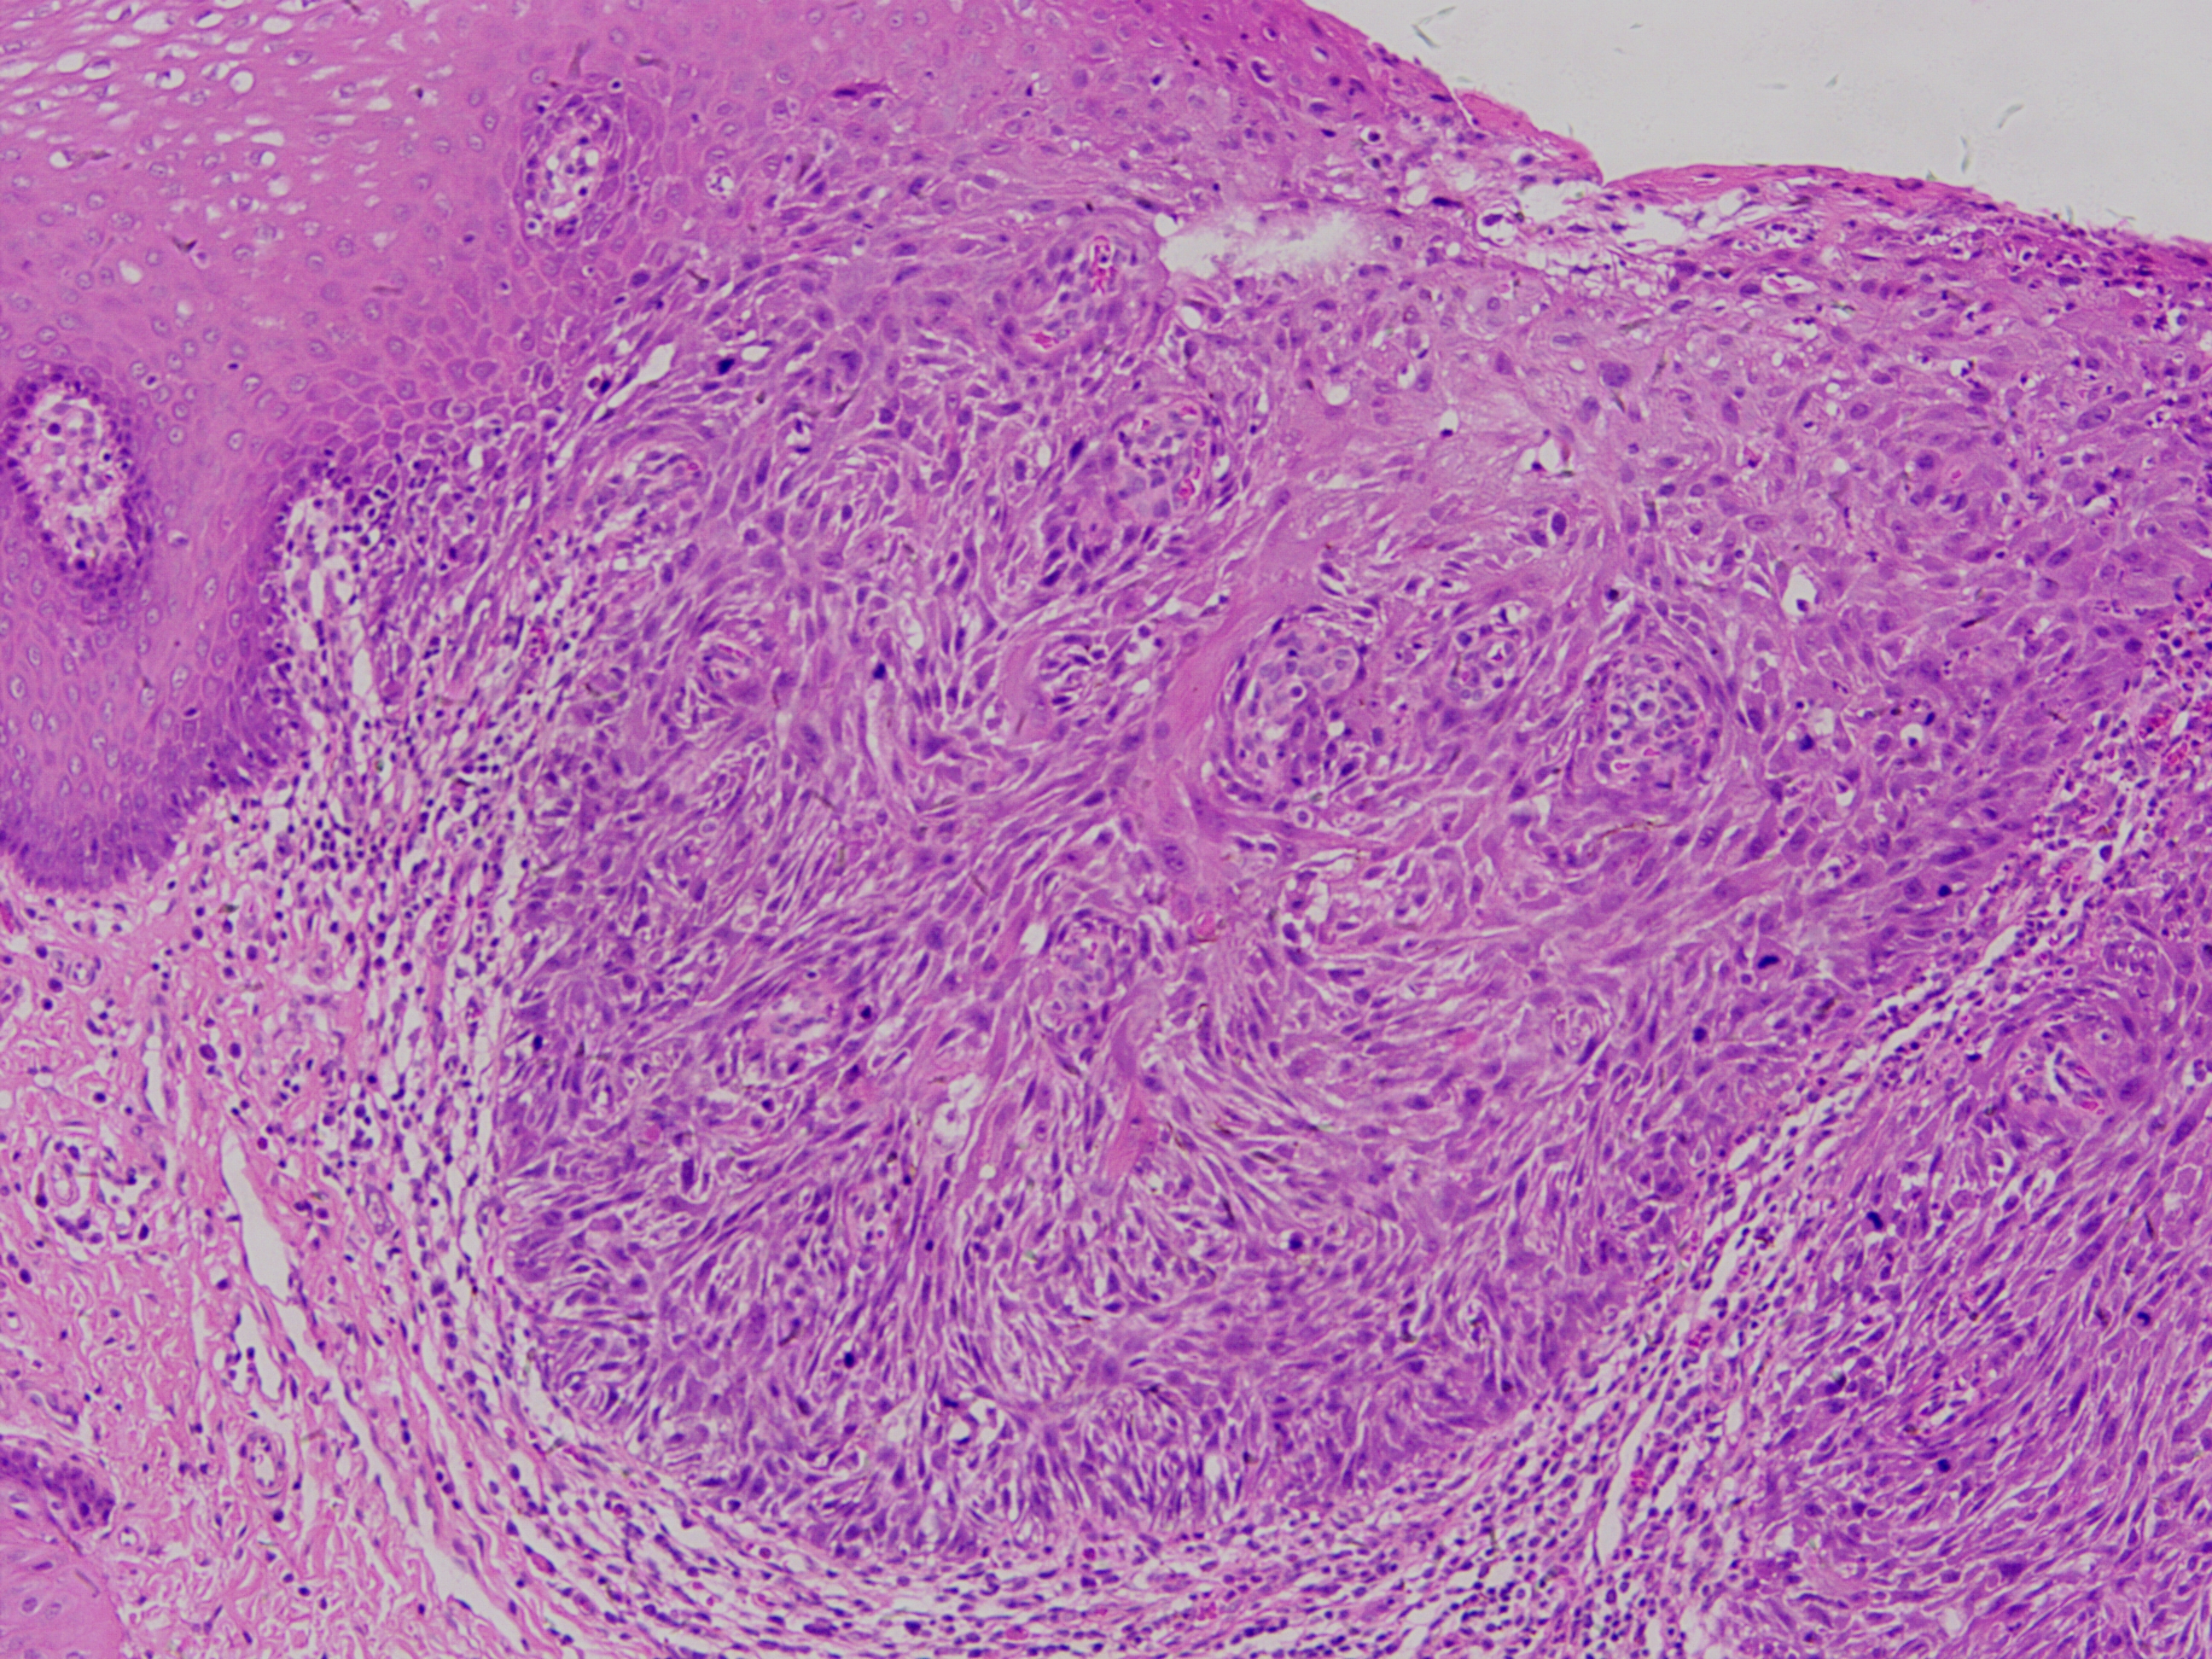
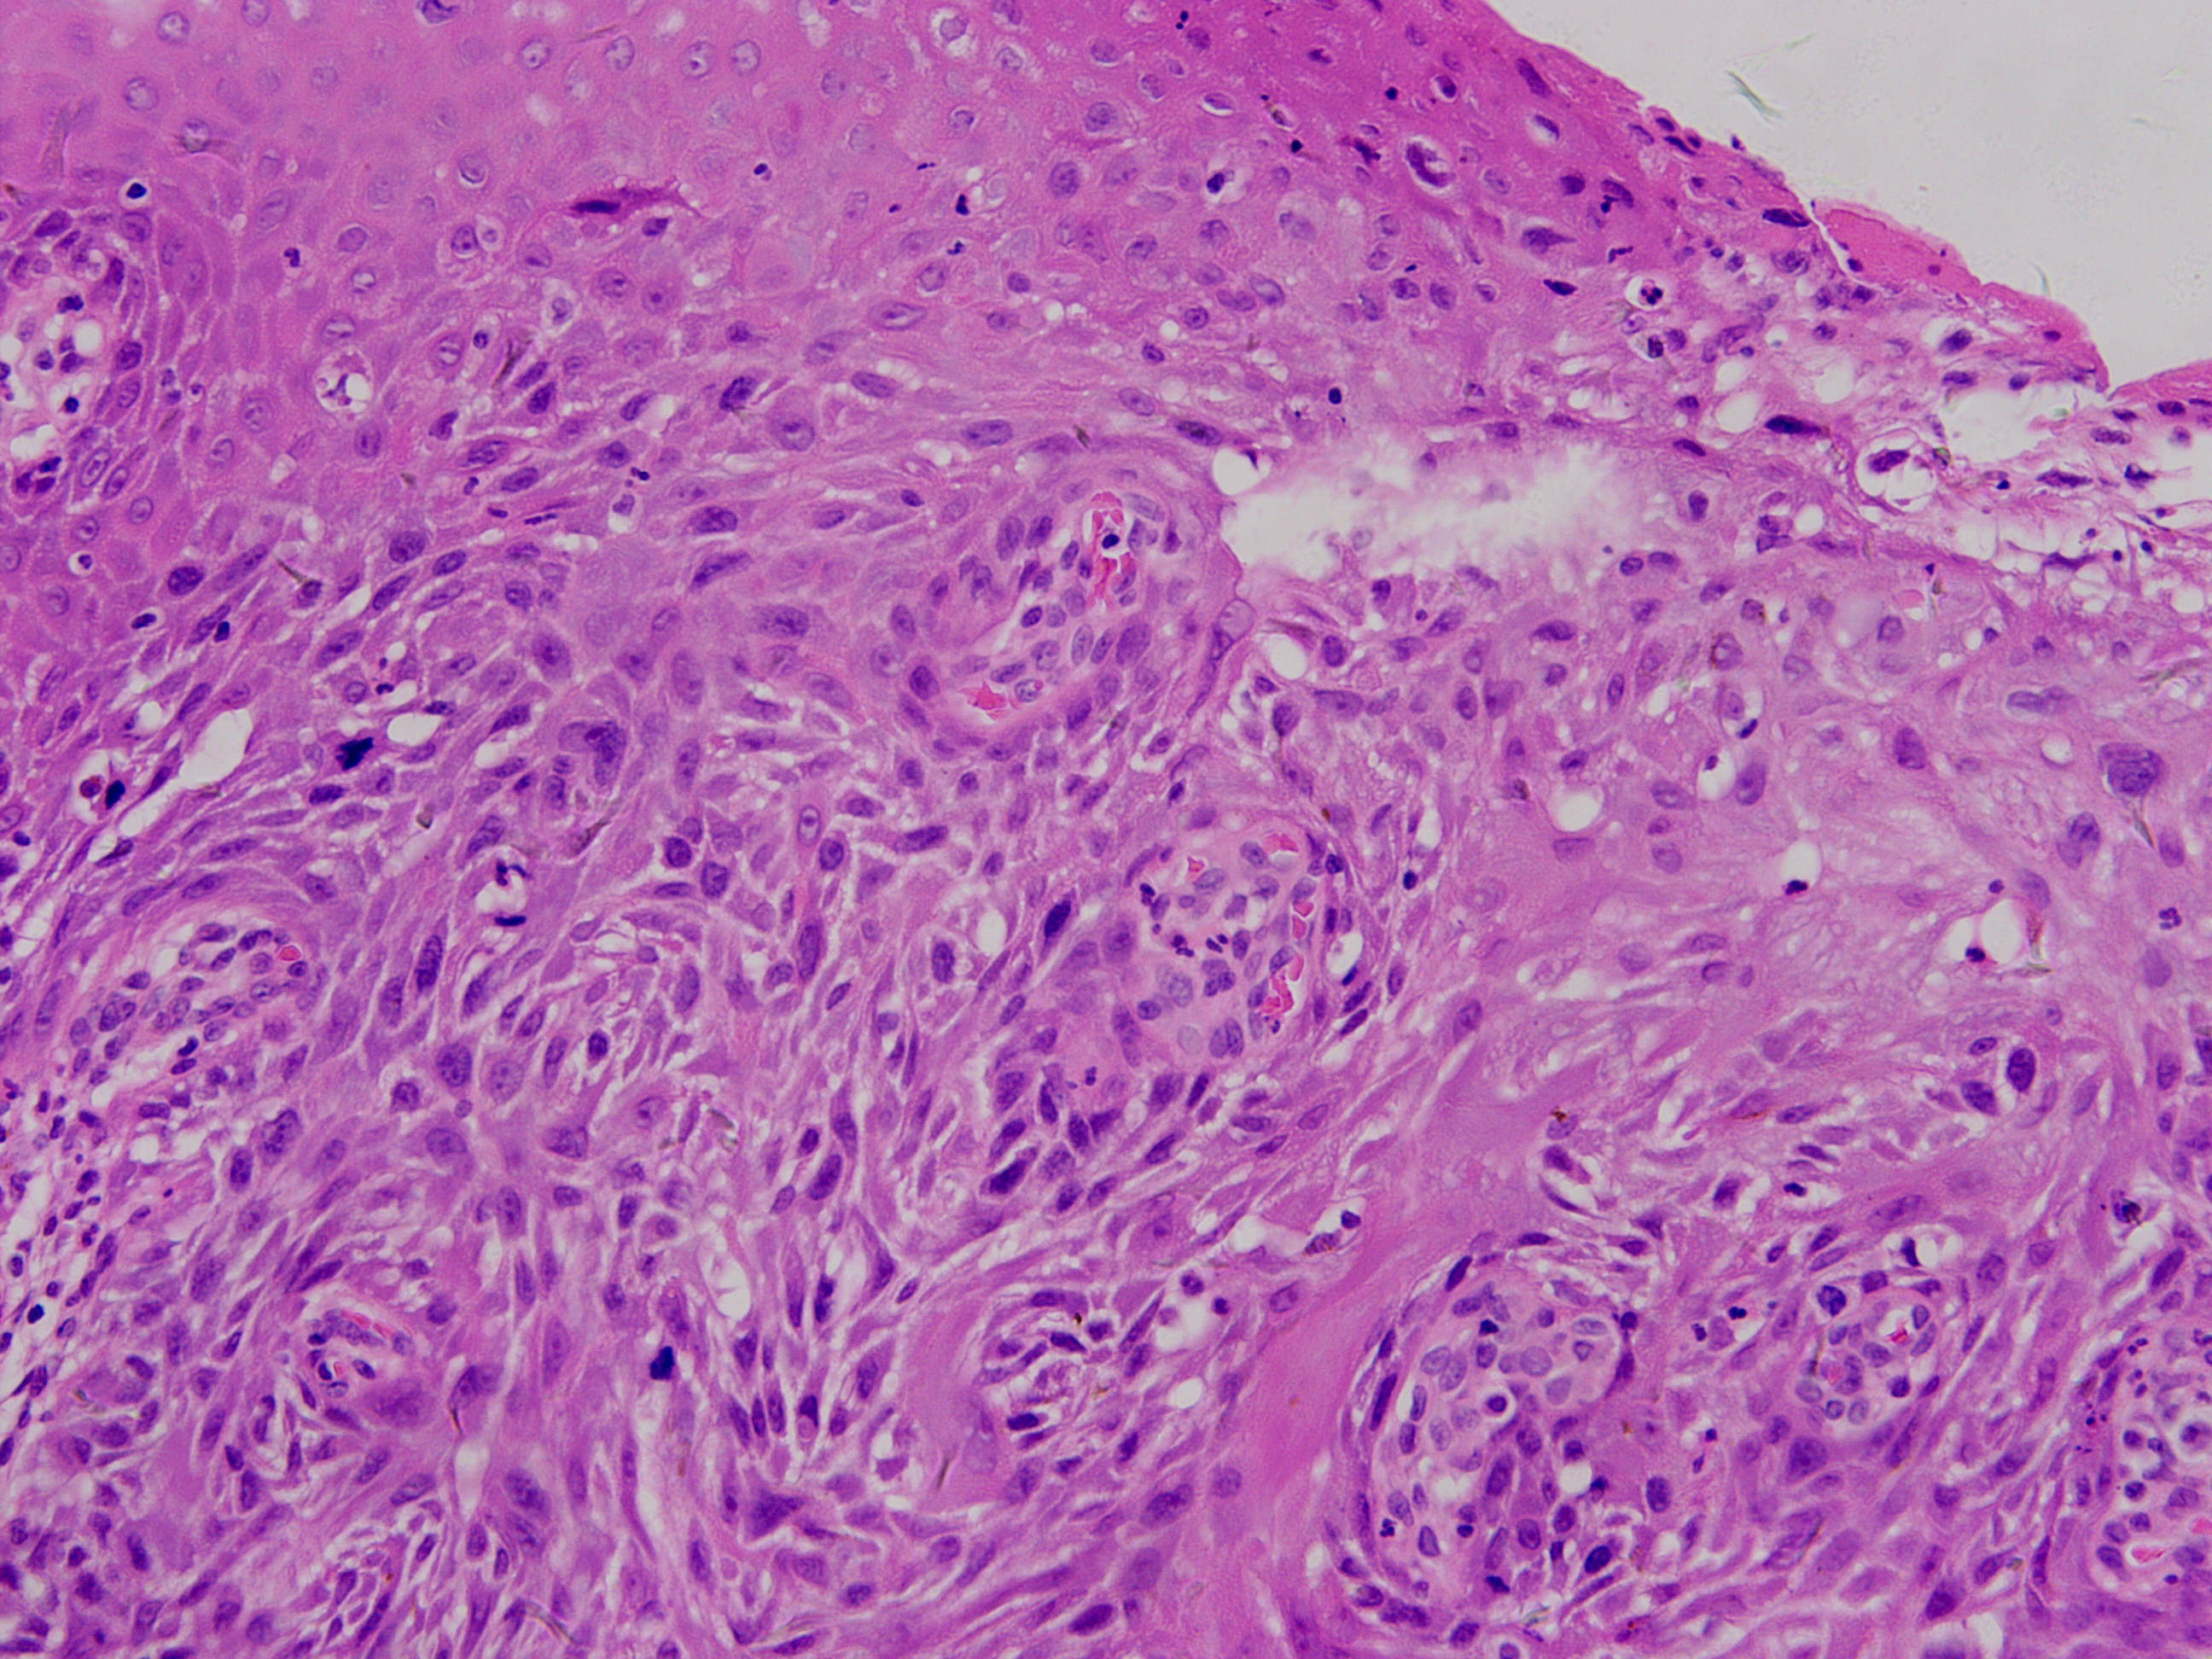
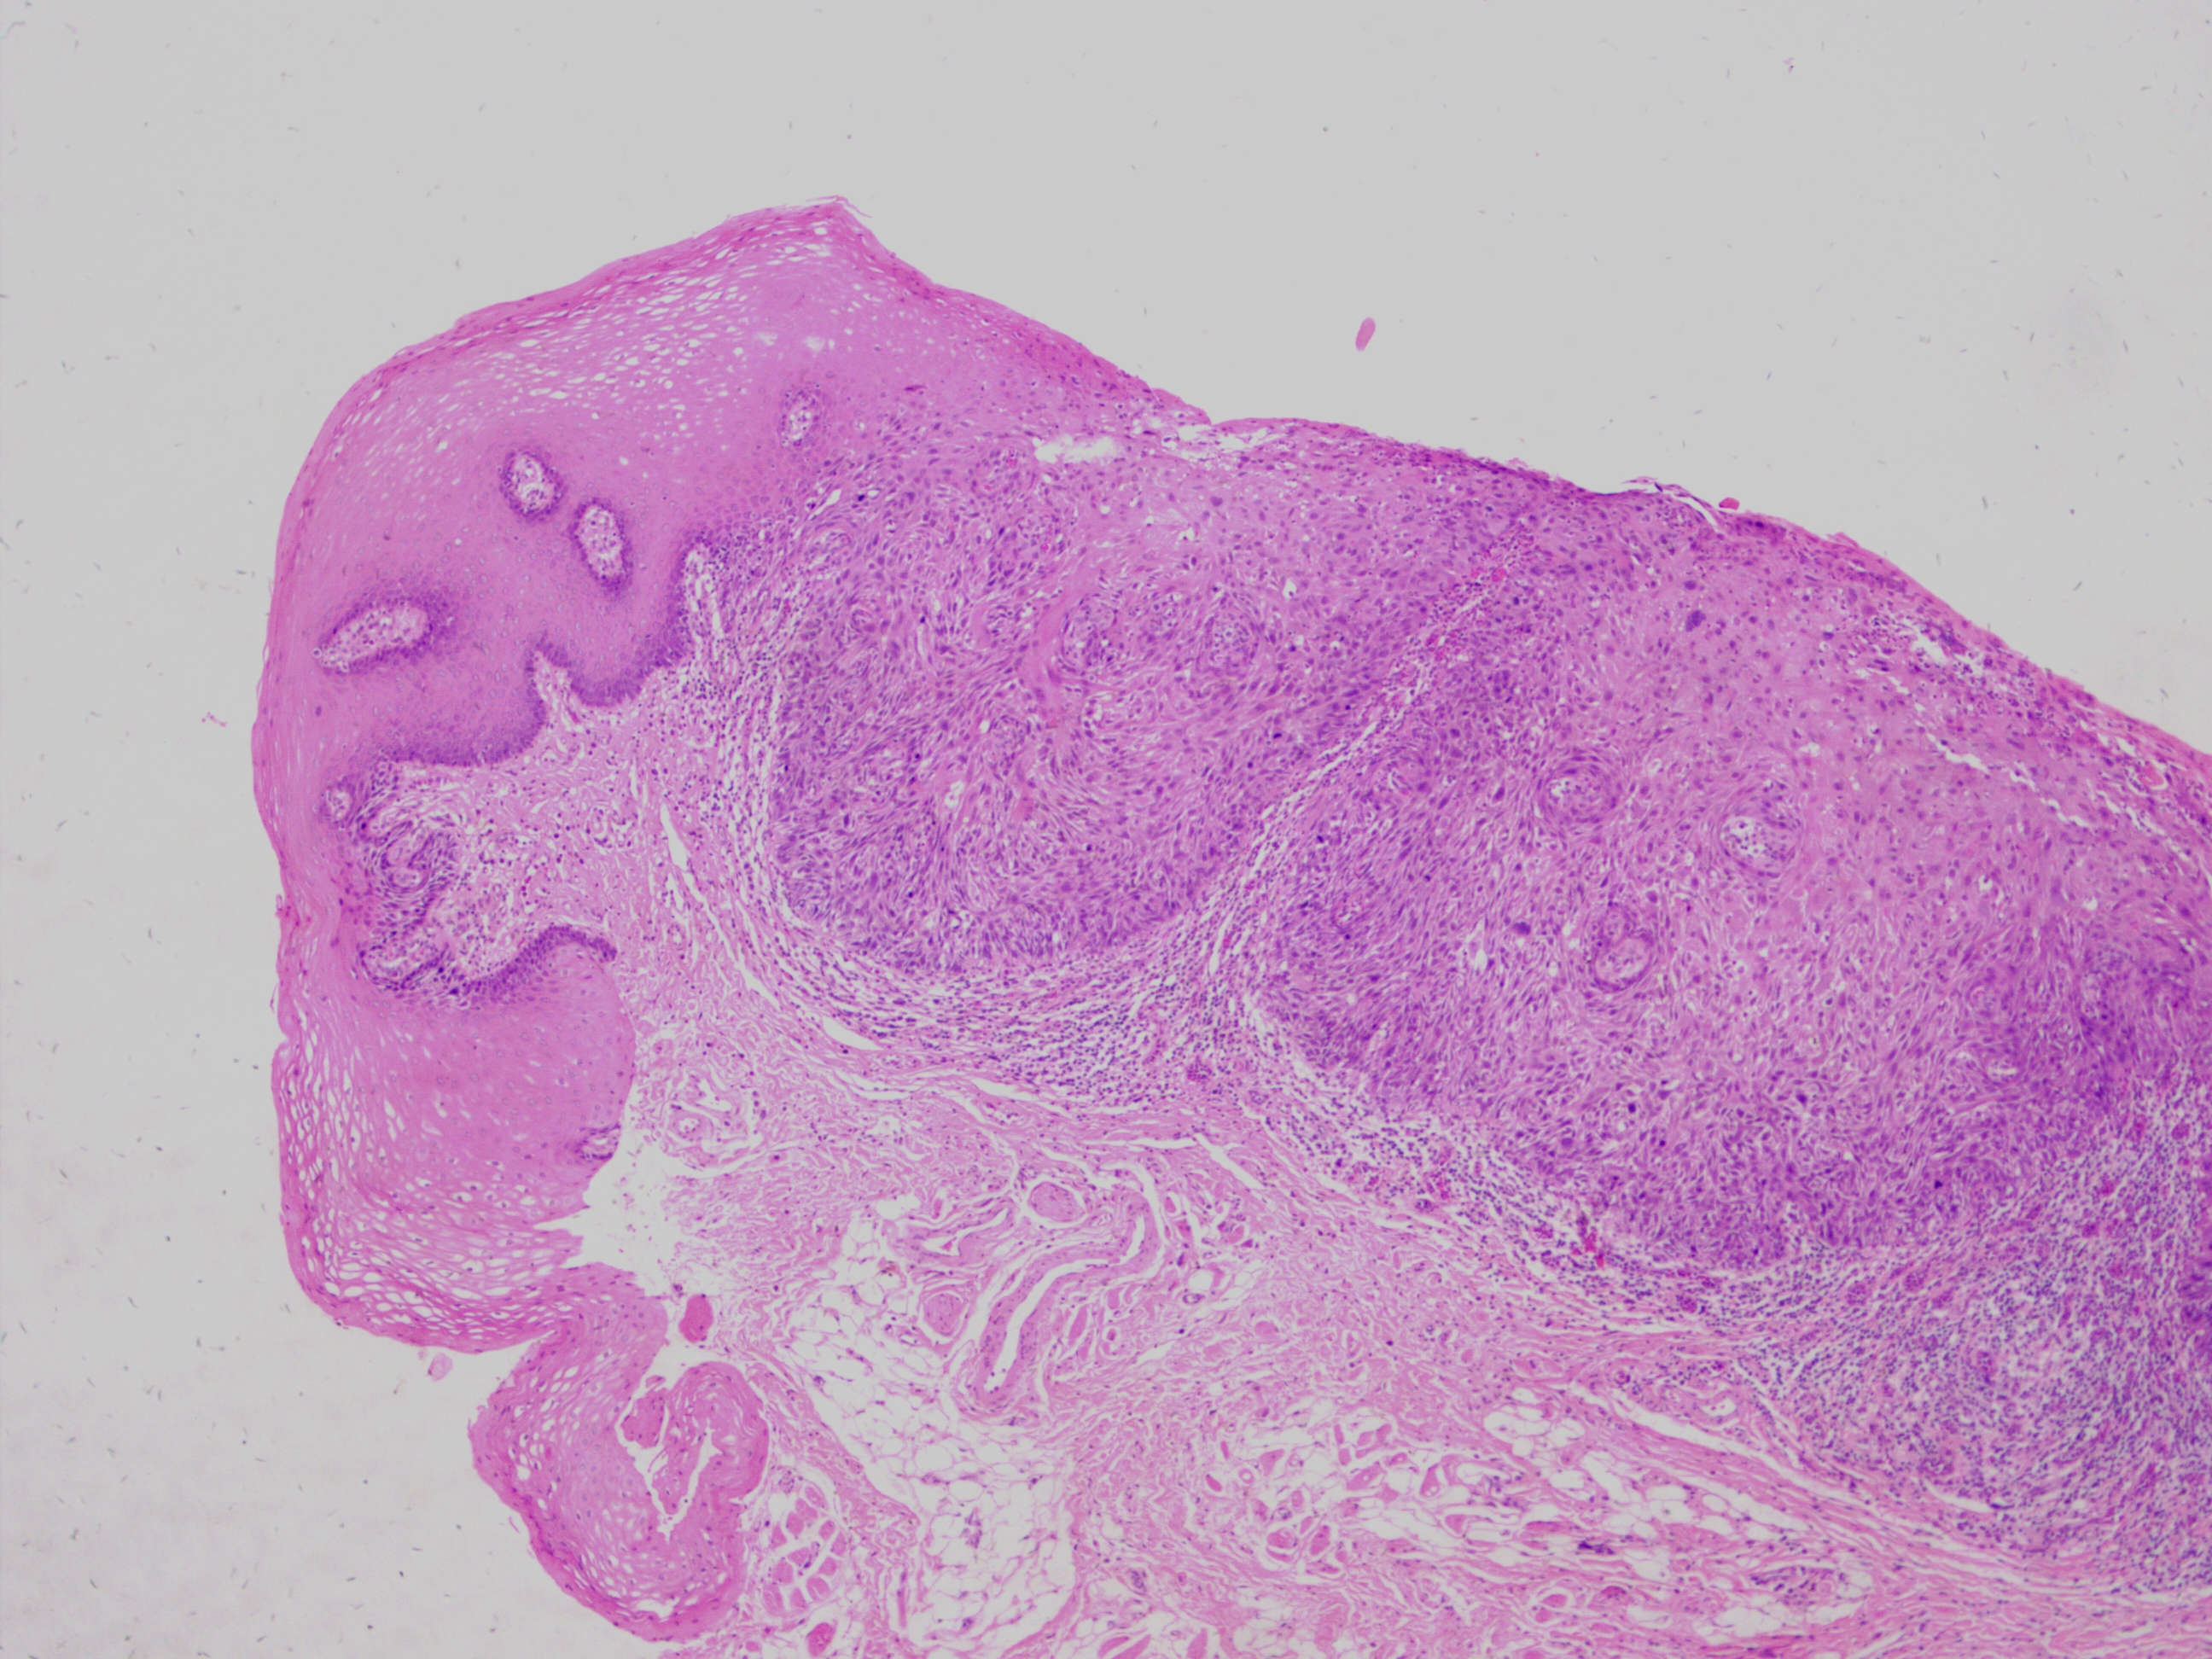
H&E-stained tissue from a patient who had surgery for a lesion of the tongue. The photos show the tumor at ×100, ×200 and ×40, in that order.
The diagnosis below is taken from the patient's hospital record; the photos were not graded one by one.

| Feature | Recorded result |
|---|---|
| Diagnosis | oral squamous cell carcinoma |
| Tumor differentiation | moderately differentiated |